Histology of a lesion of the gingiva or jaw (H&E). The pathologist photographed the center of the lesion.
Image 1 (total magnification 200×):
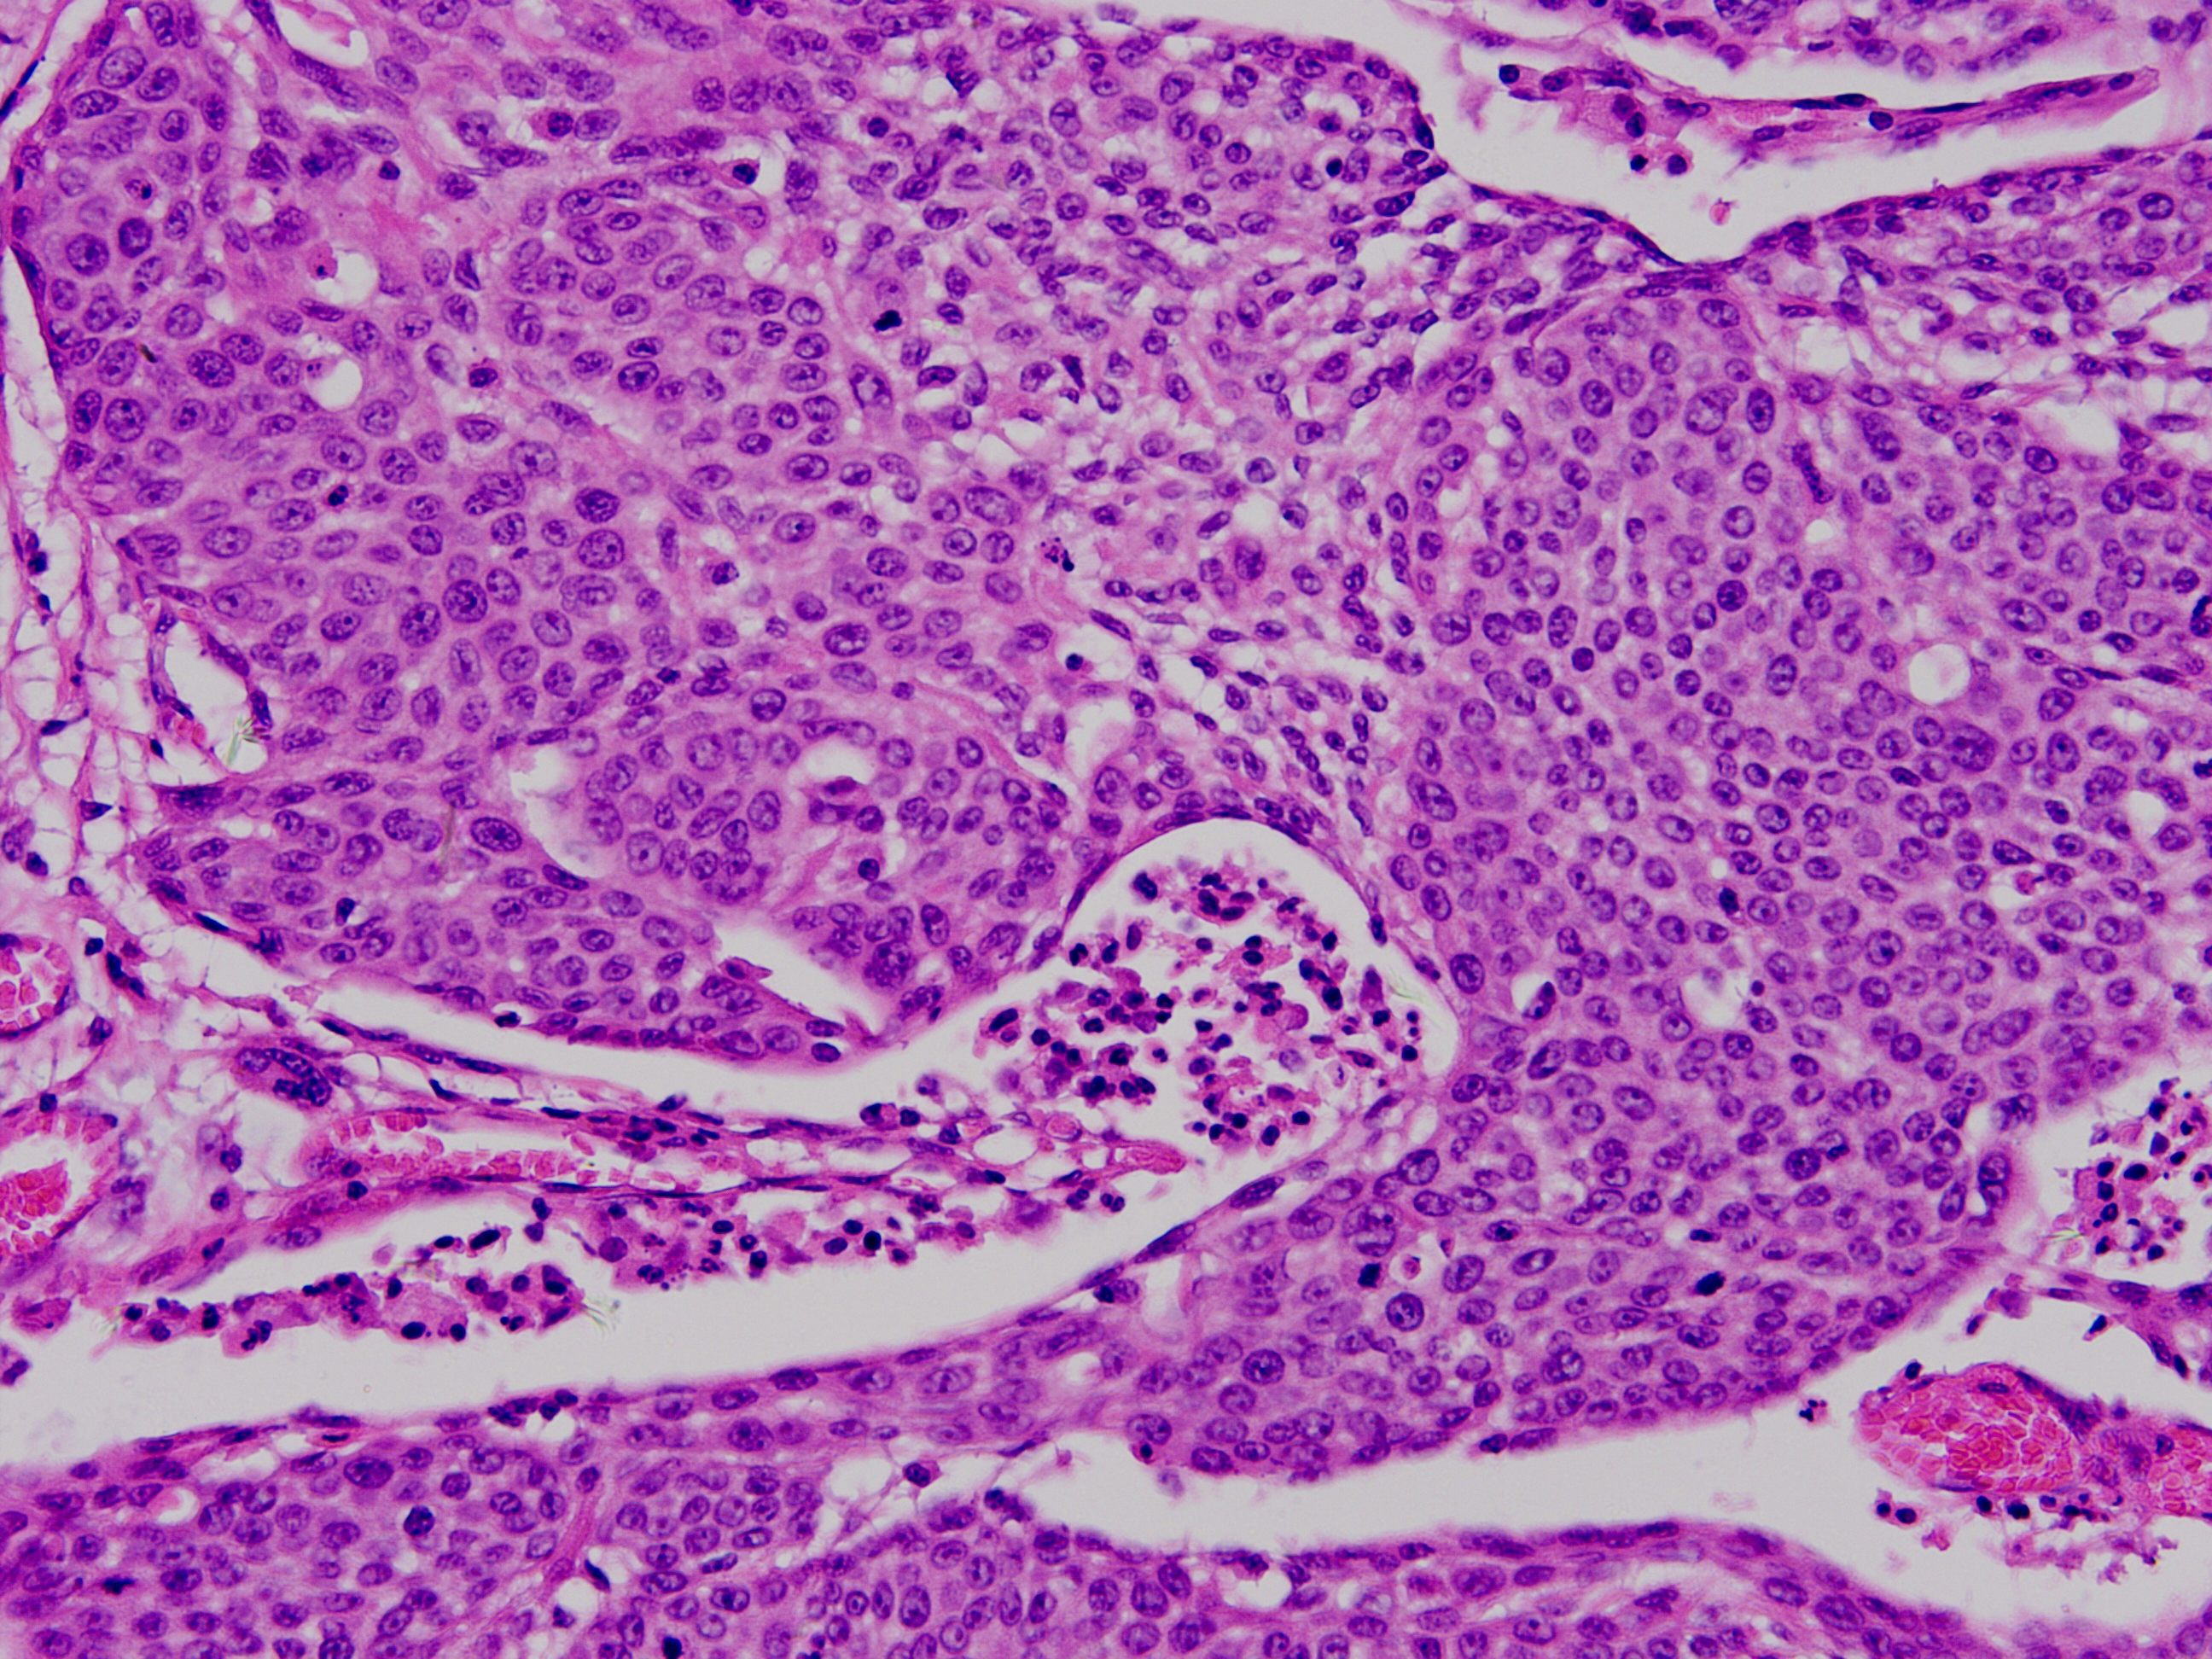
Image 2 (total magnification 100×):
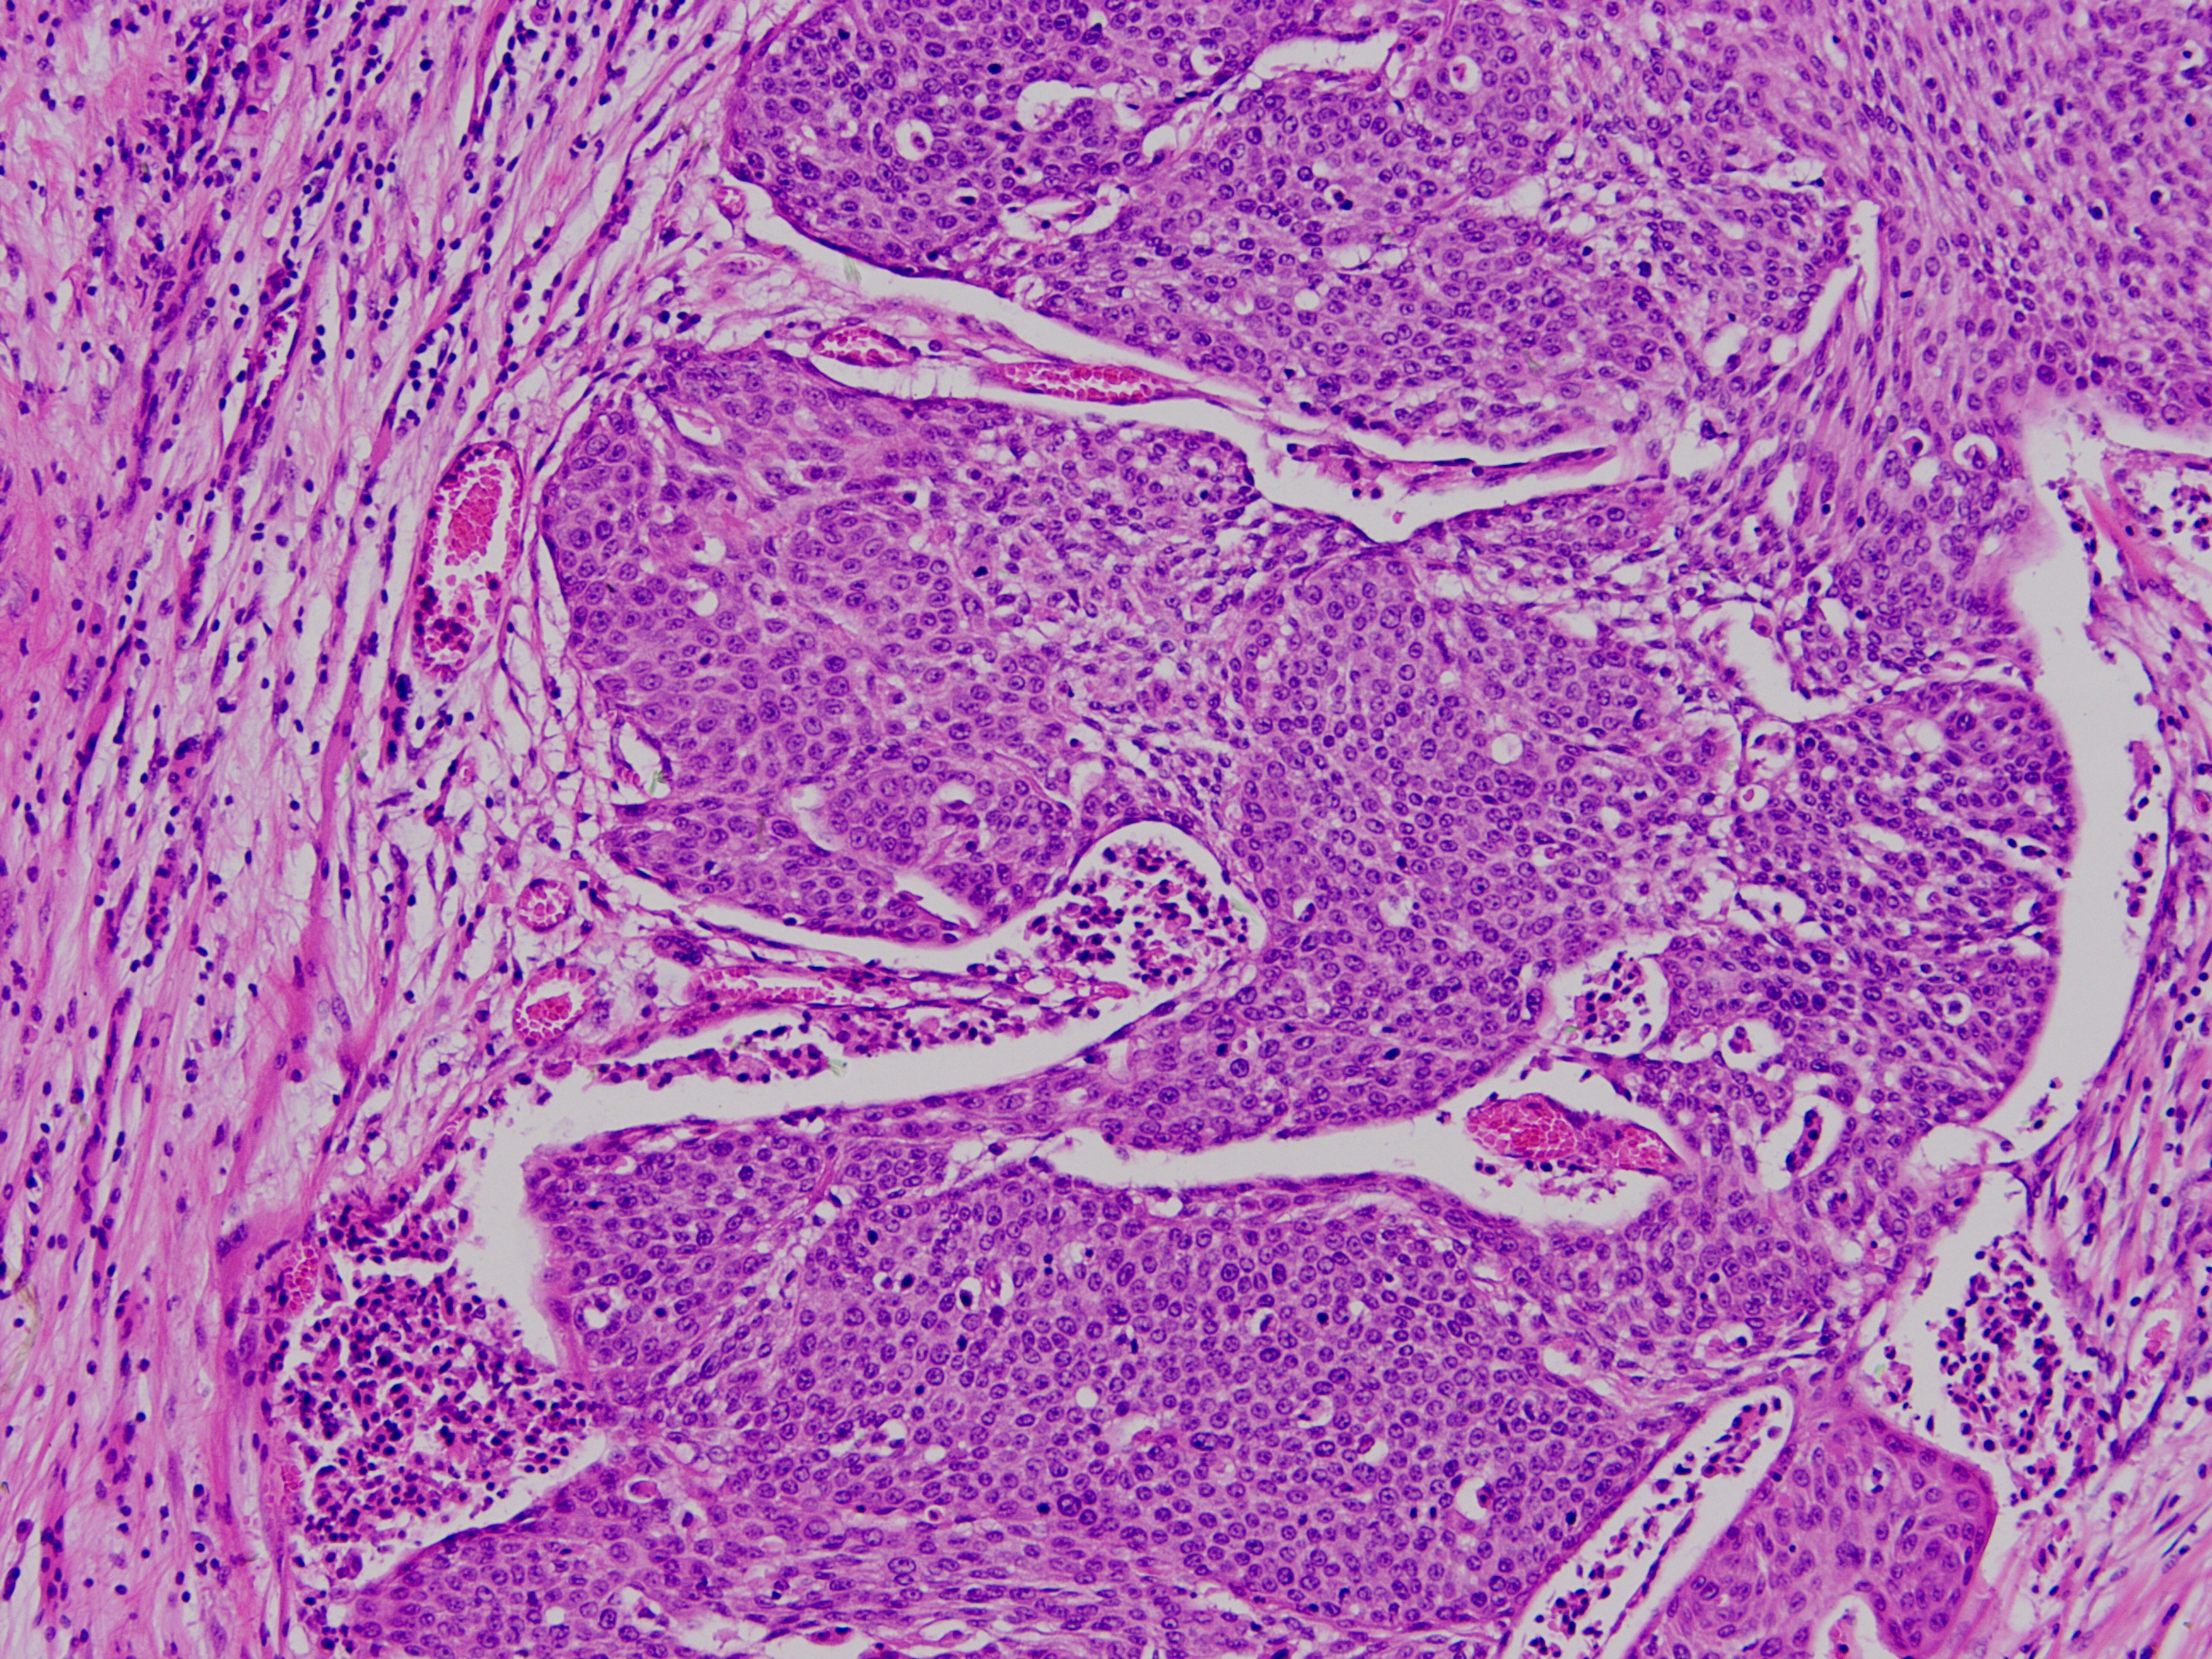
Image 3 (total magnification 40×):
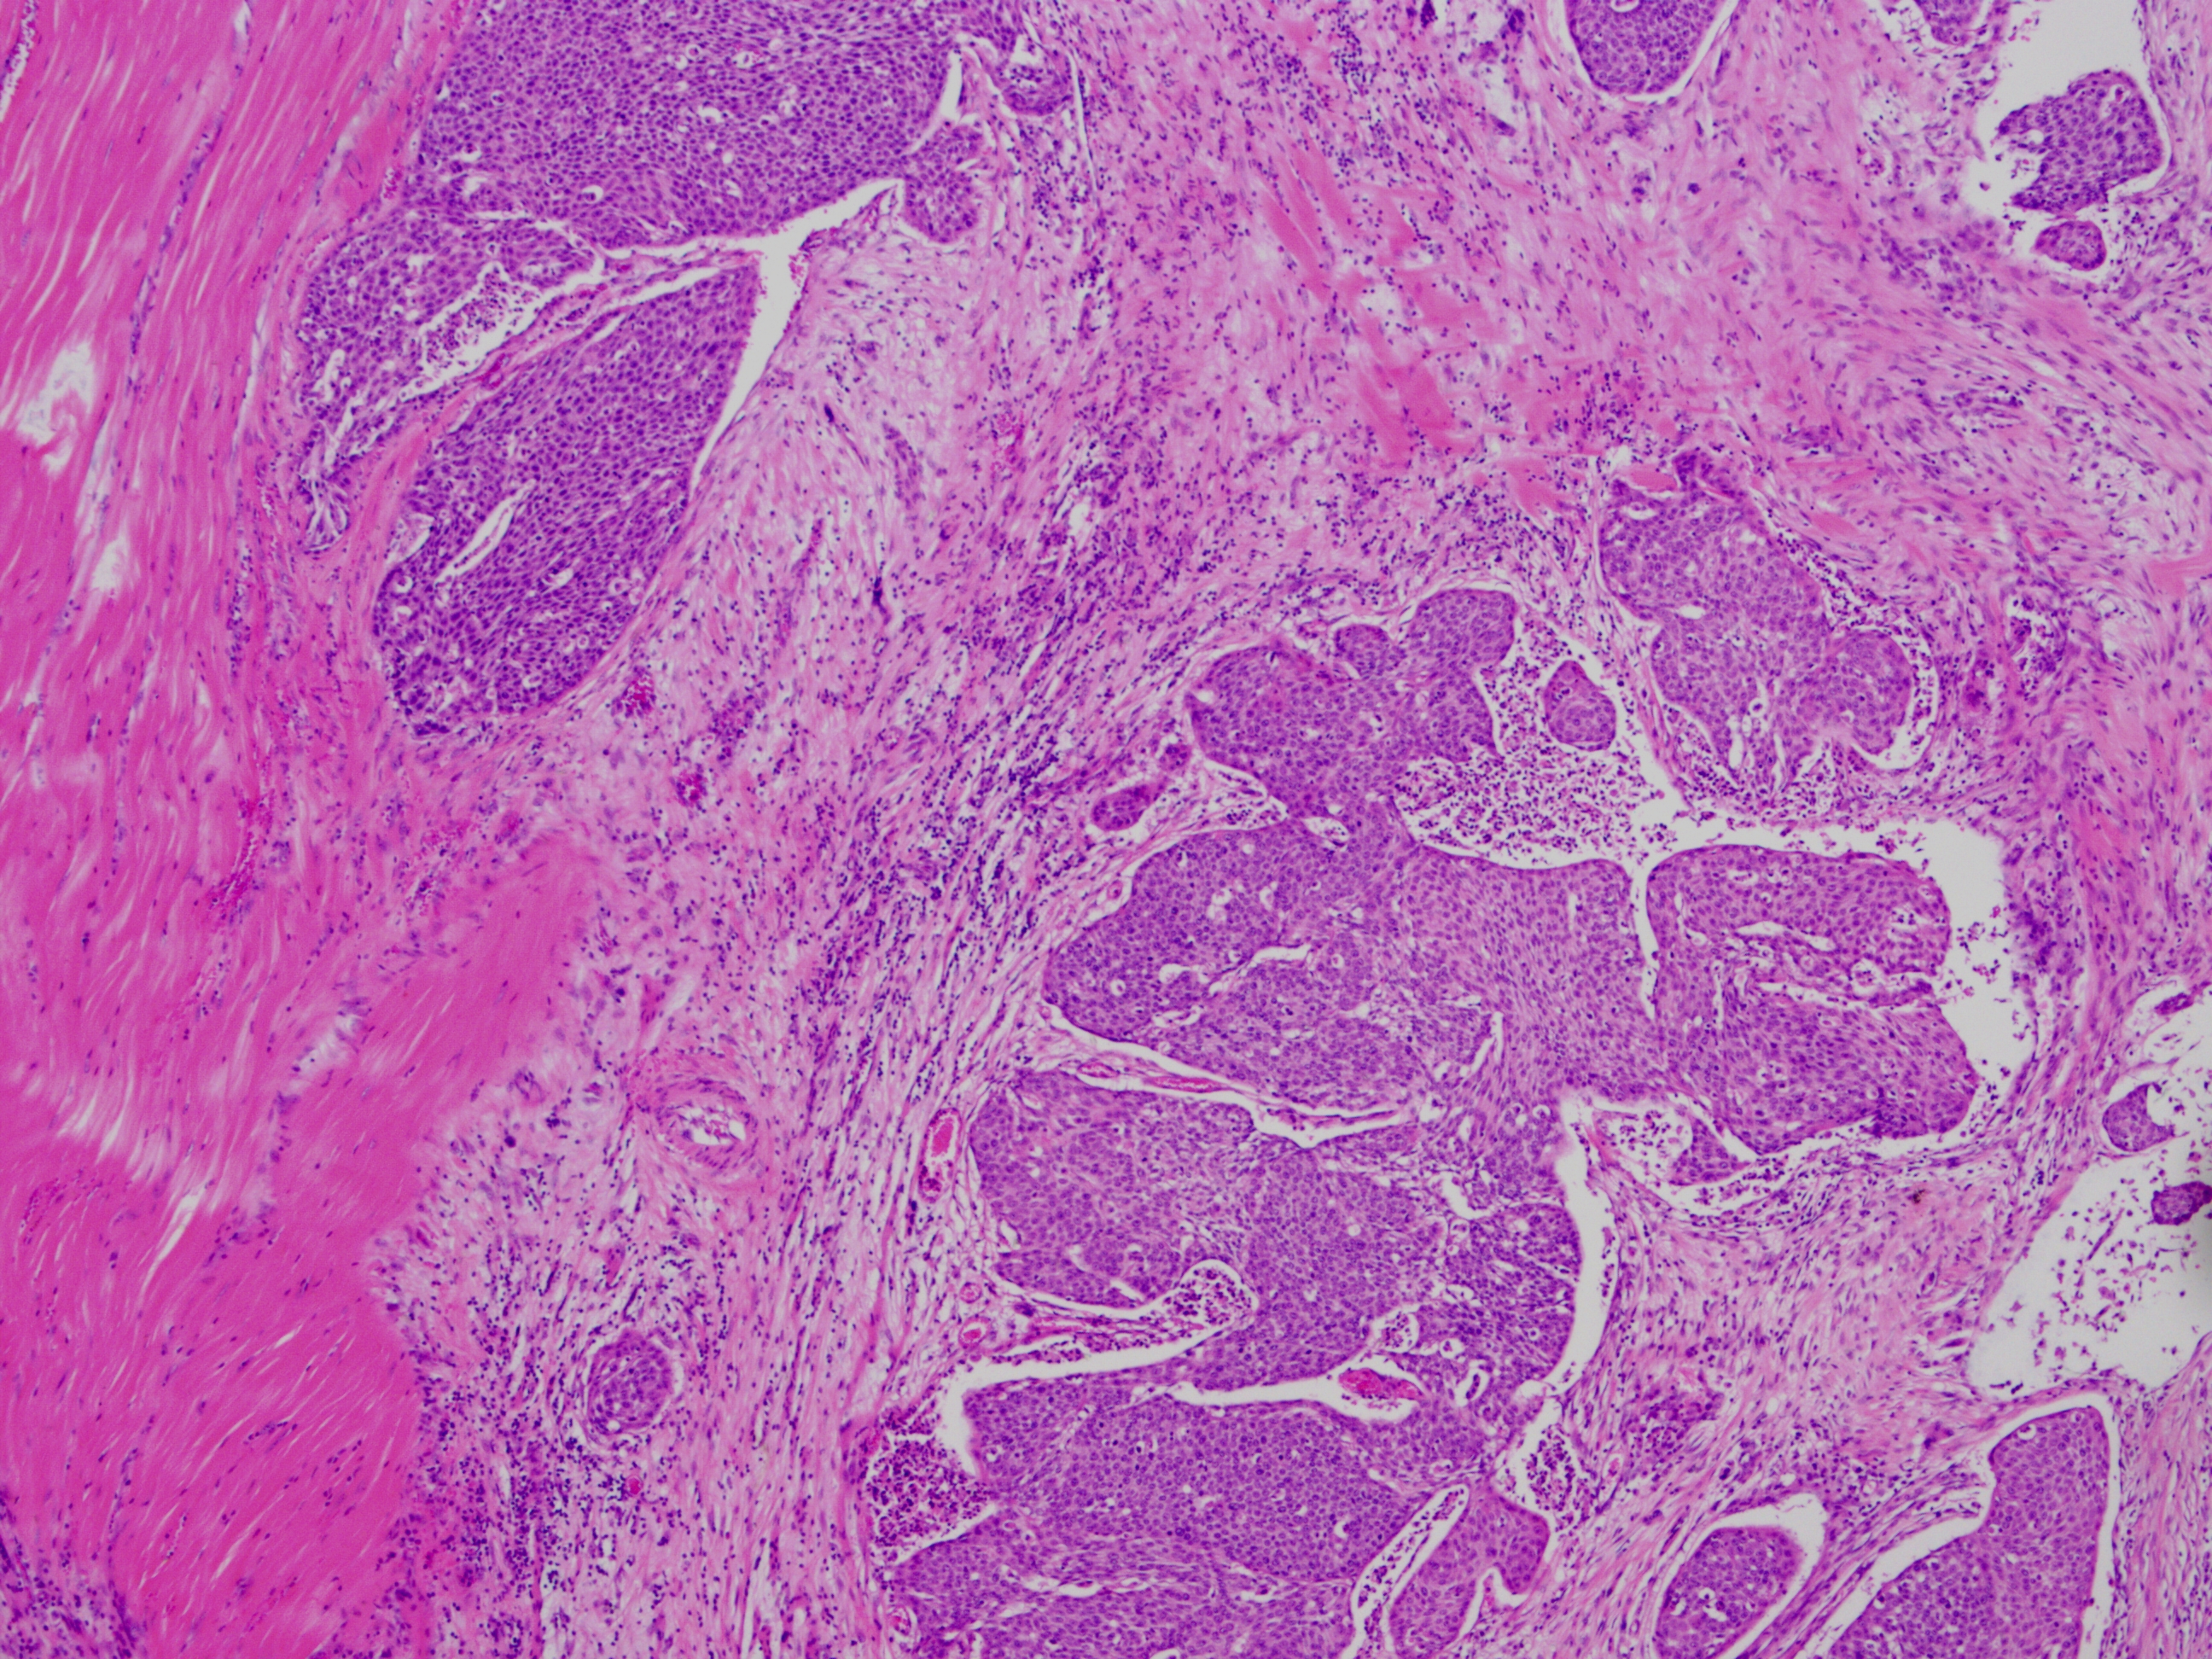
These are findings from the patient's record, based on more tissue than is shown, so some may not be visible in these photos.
The diagnosis is poorly differentiated squamous cell carcinoma (G3). Recorded findings include vascular invasion and metastasis to head and neck lymph nodes. The record shows no perineural invasion. The surgical margin was recorded as clear of tumor.